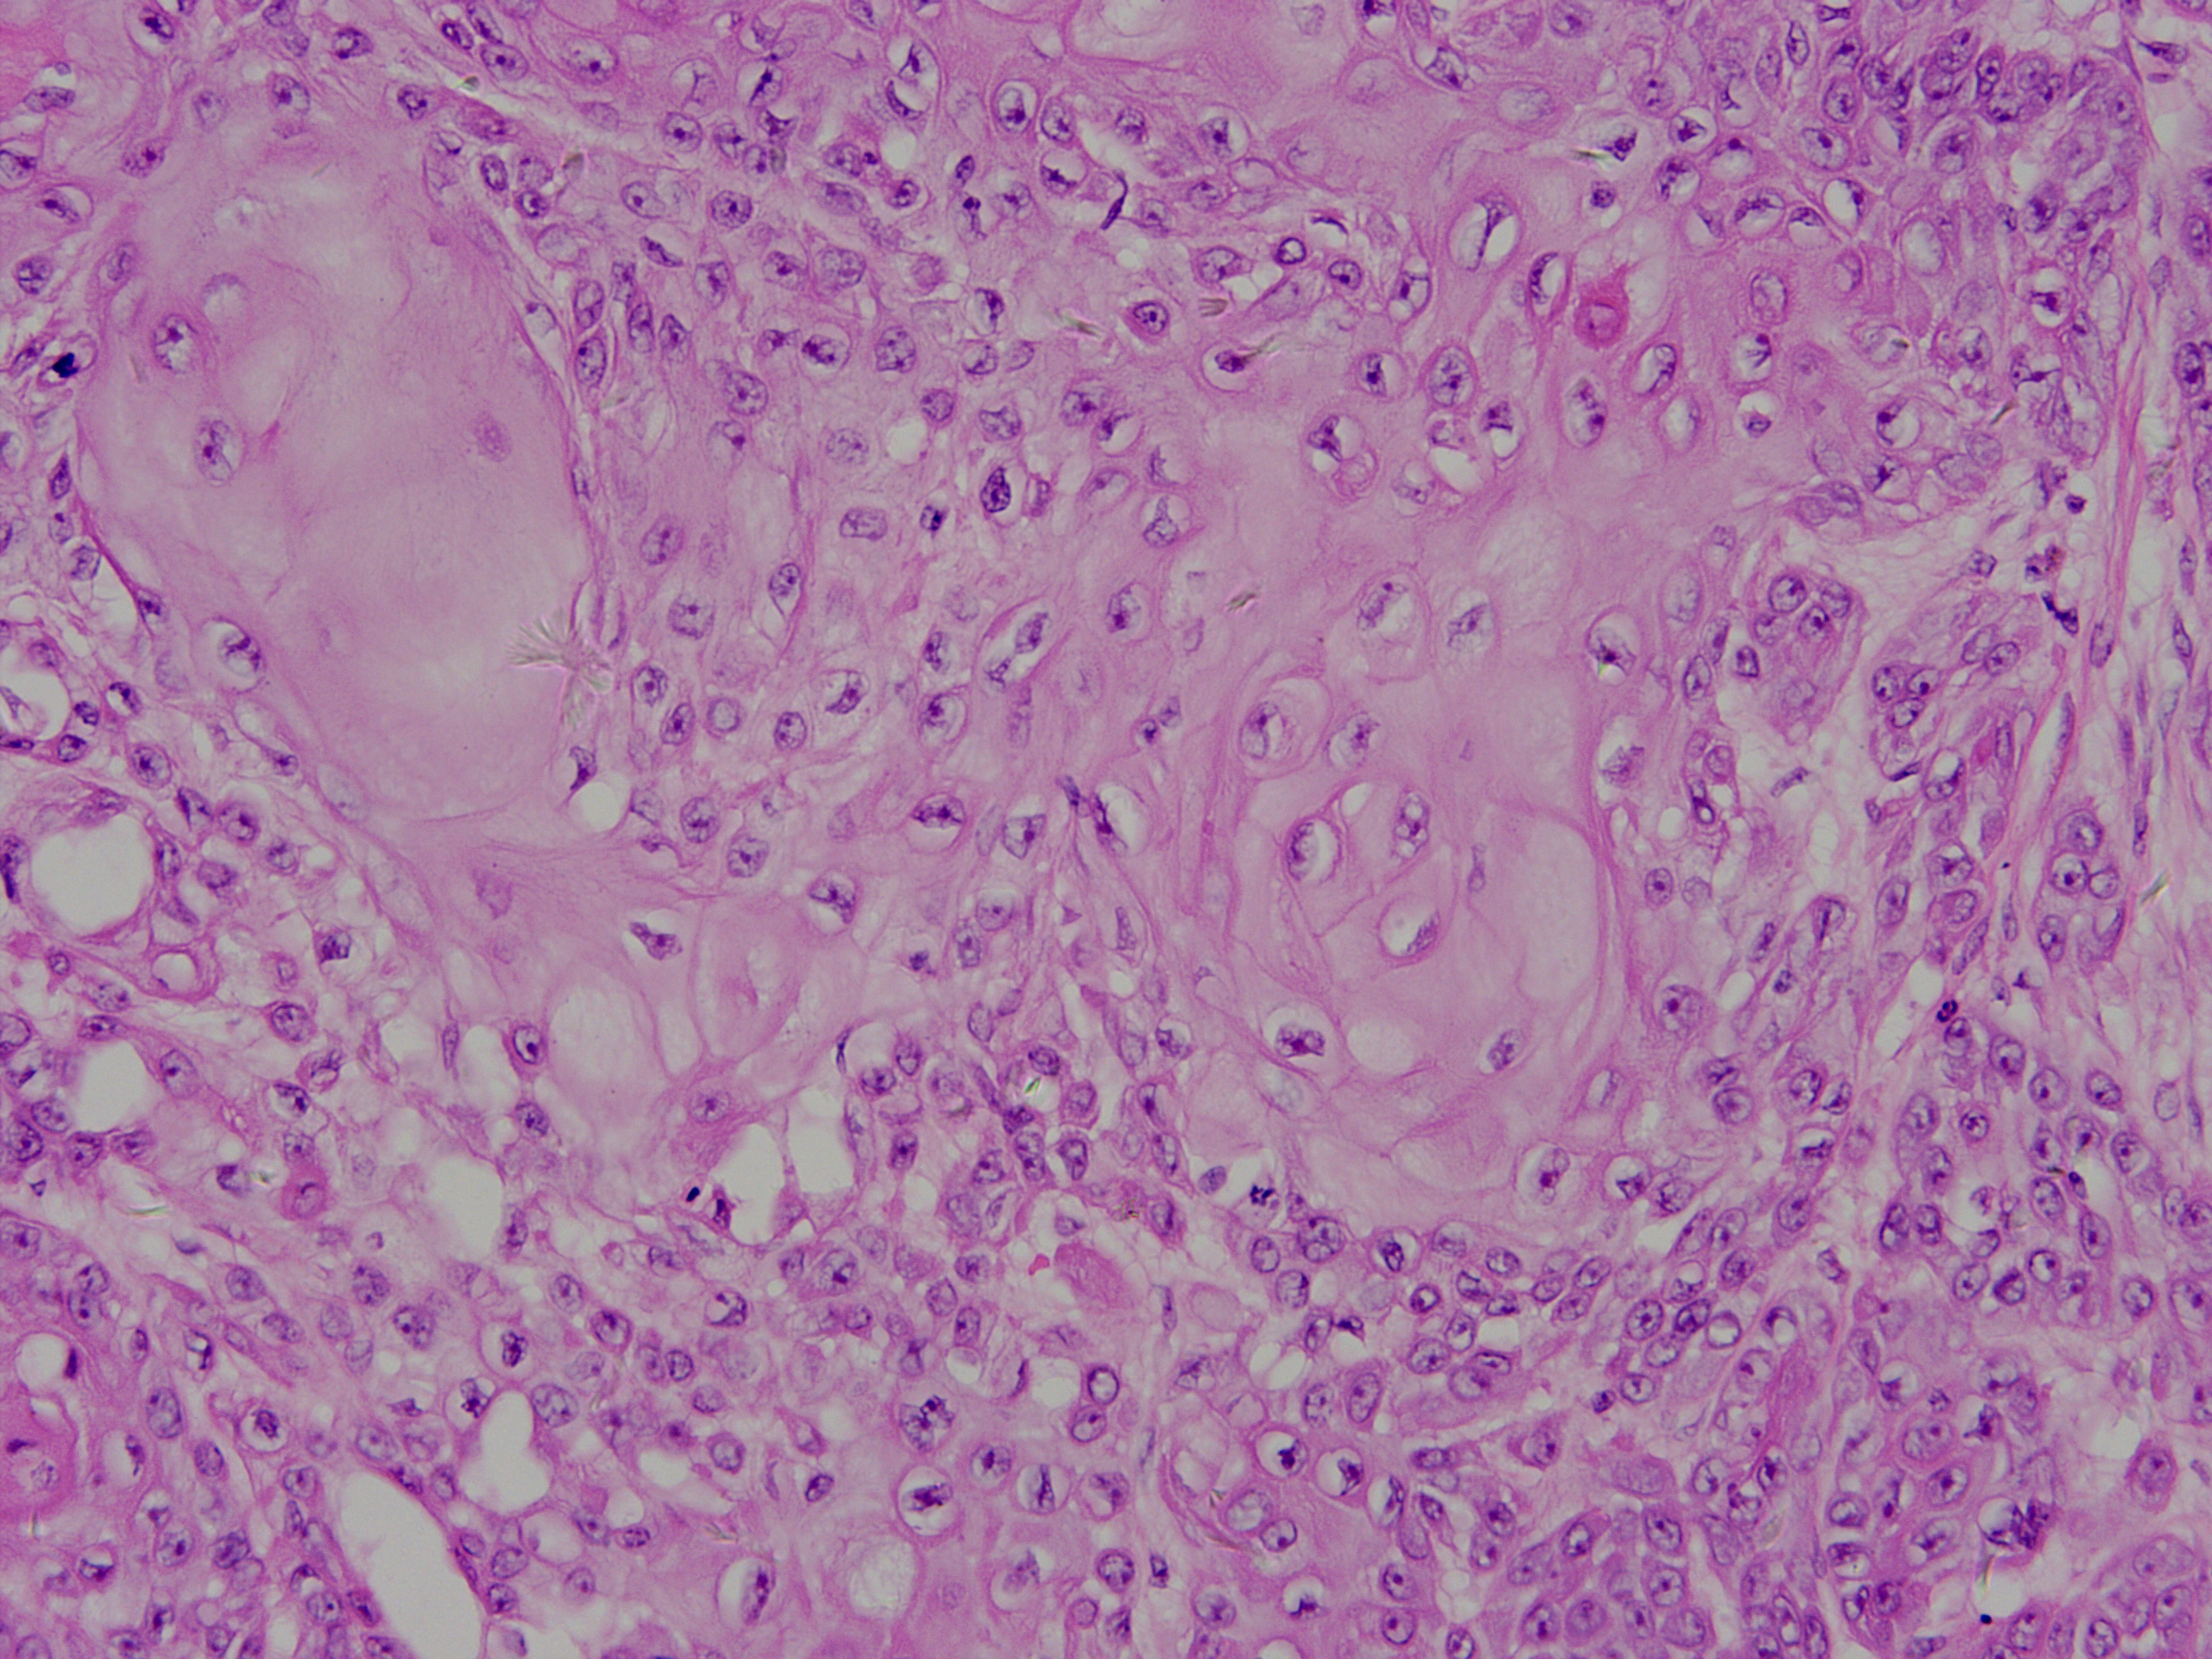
View 1: original magnification ×200.
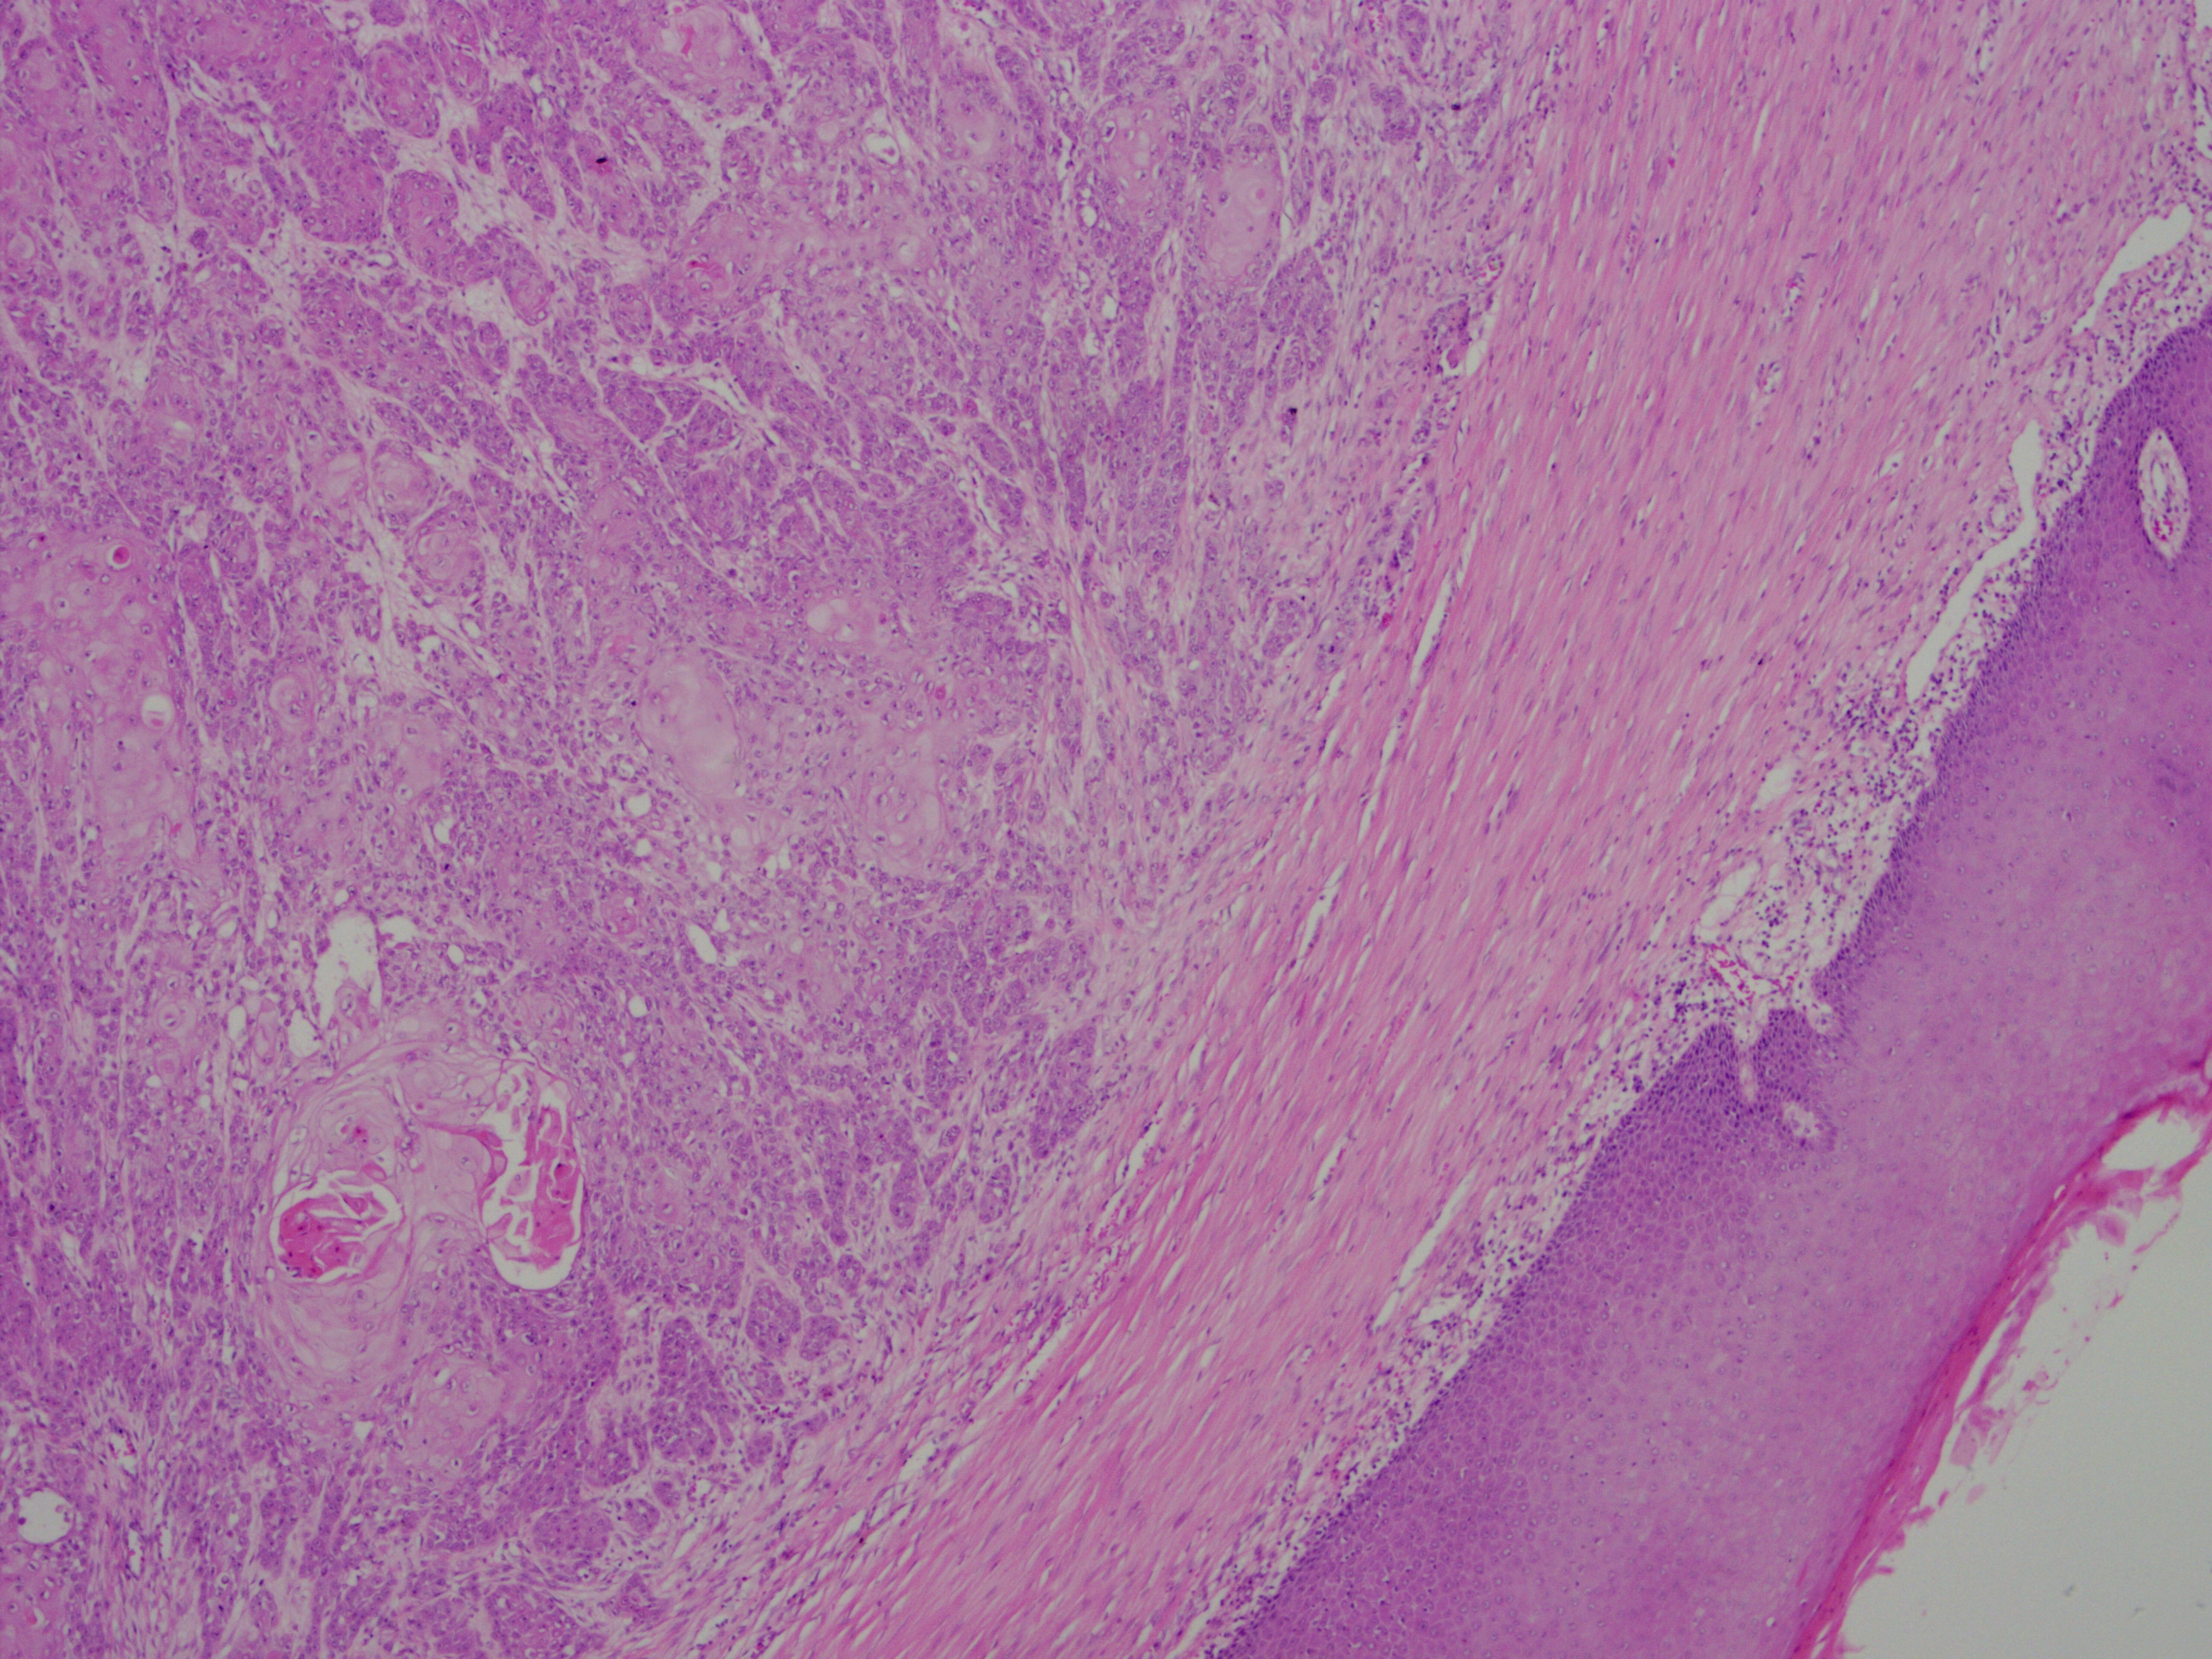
View 2: original magnification ×40.
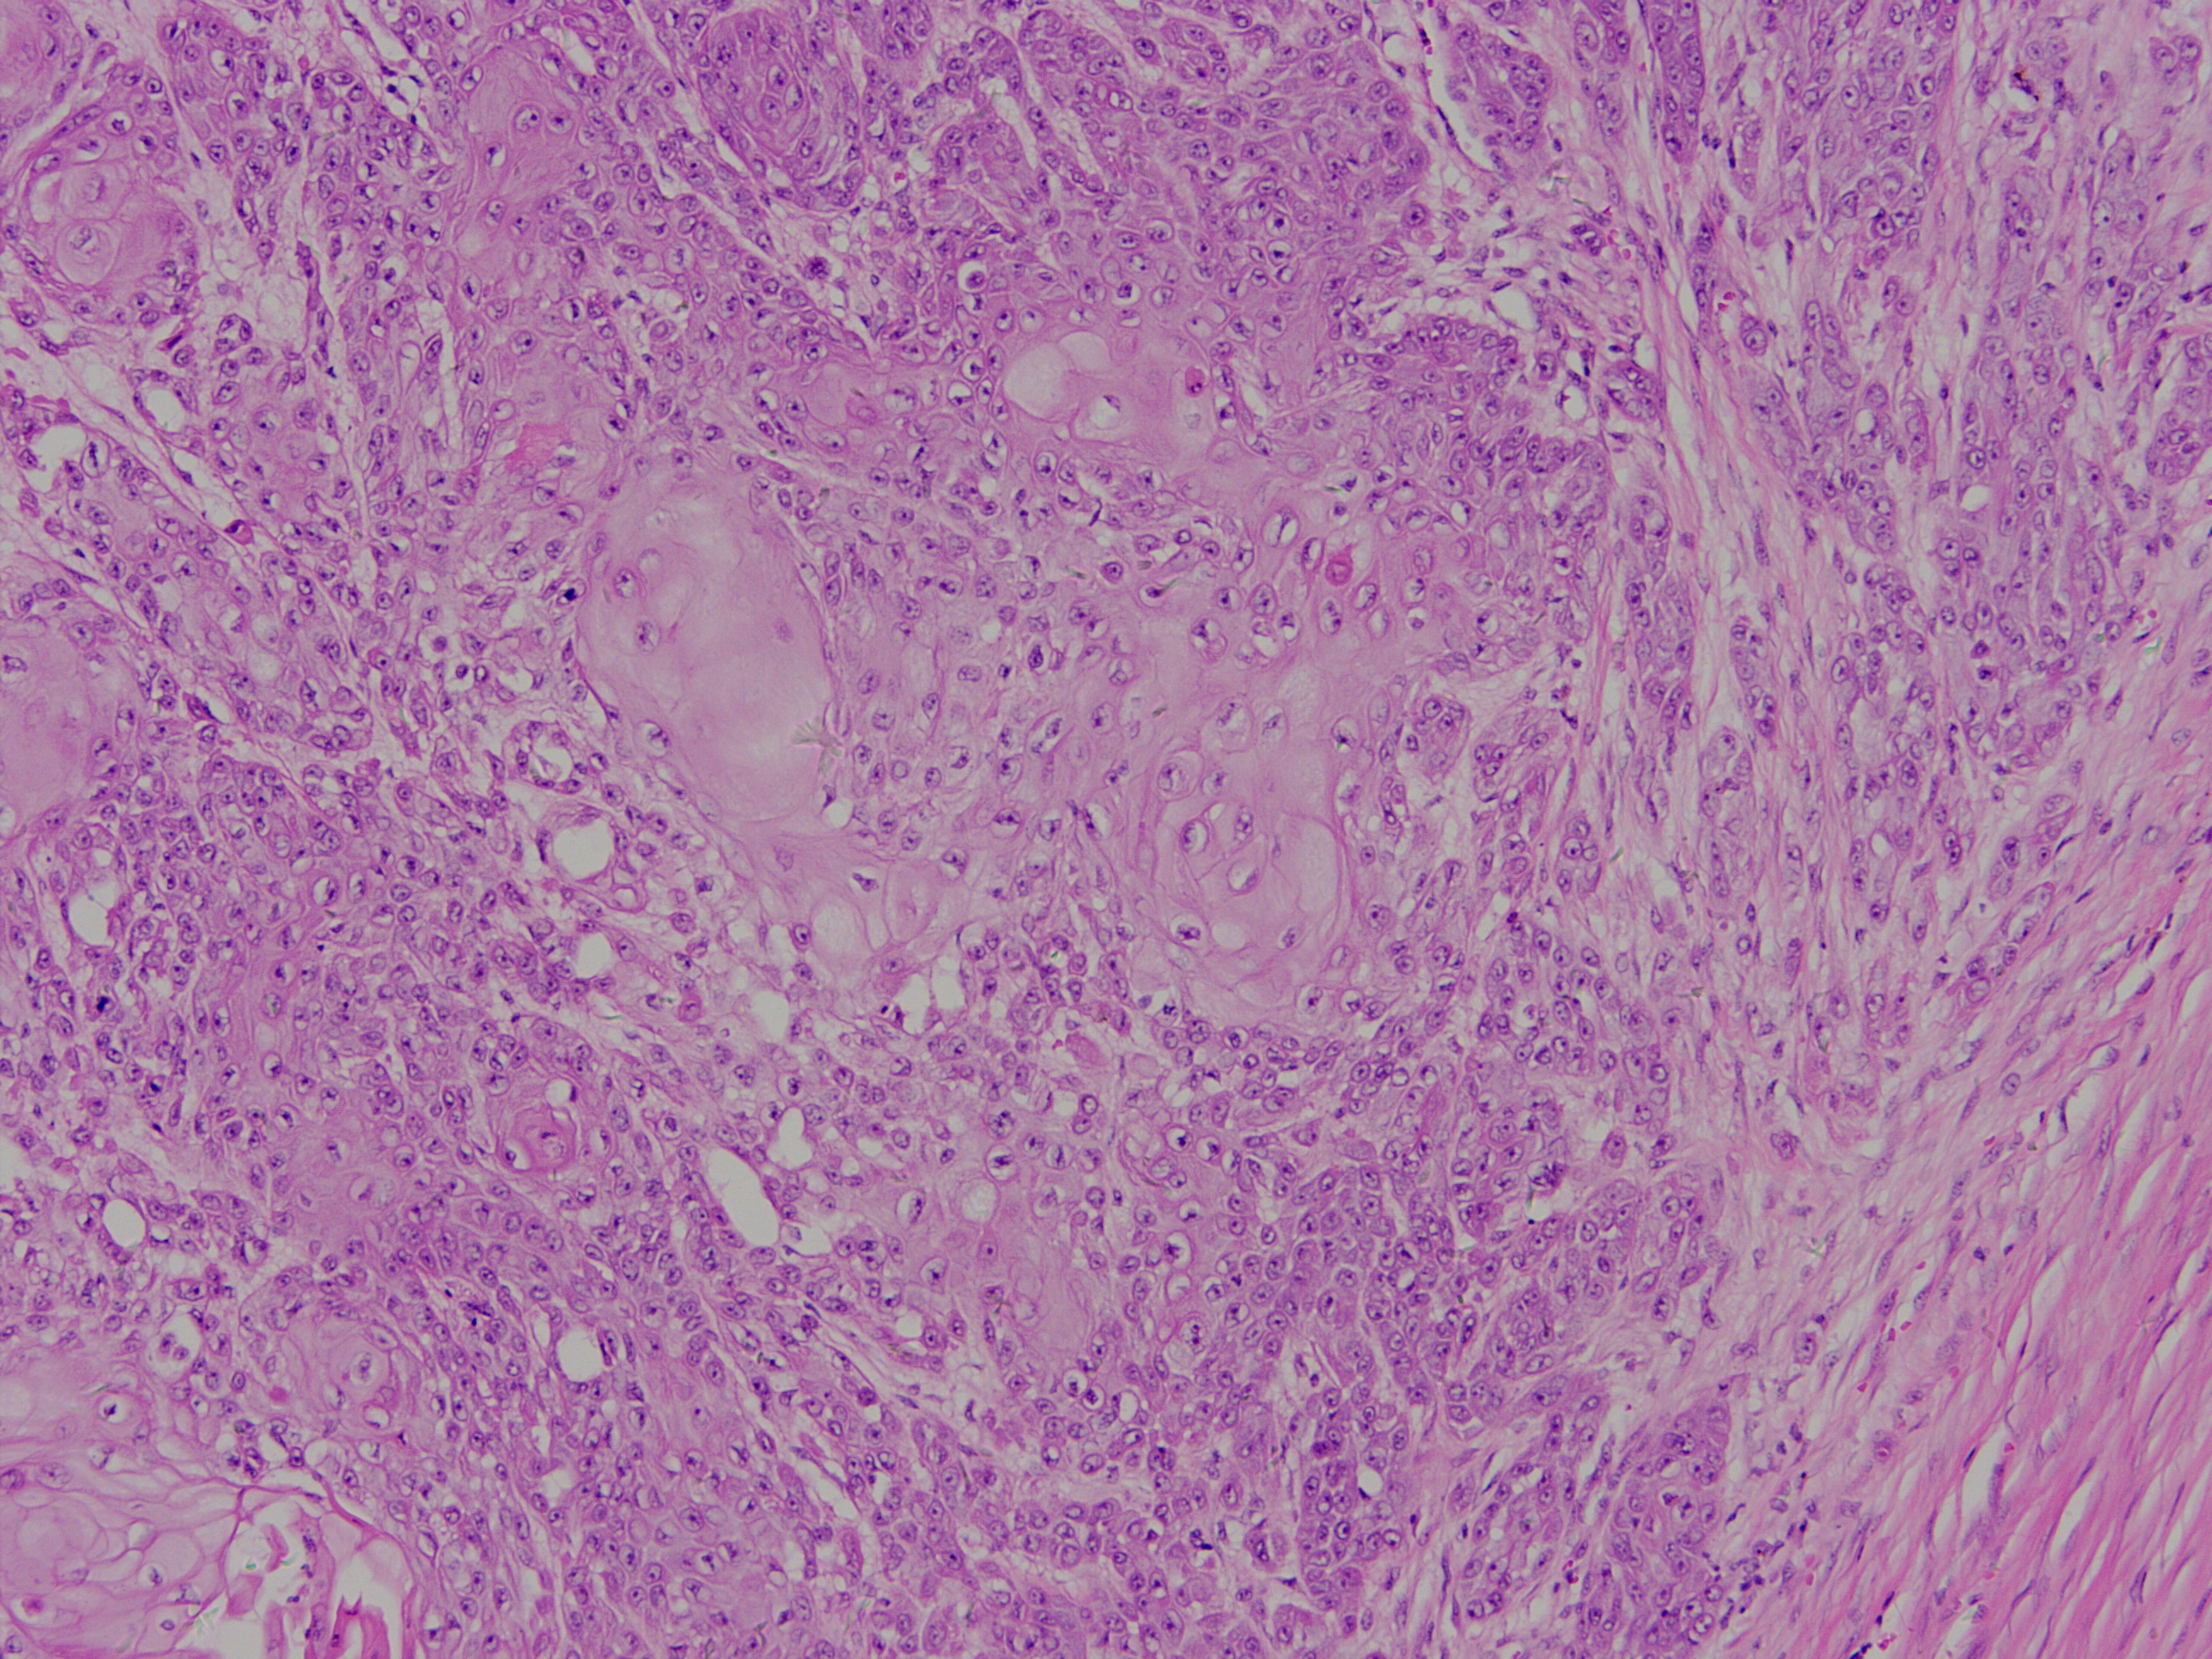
View 3: original magnification ×100.
Three views of one area: a lesion removed from the buccal mucosa, stained with H&E, showing the tumor.
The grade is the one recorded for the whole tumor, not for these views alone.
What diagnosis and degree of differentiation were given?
Well differentiated squamous cell carcinoma of the inner cheek.